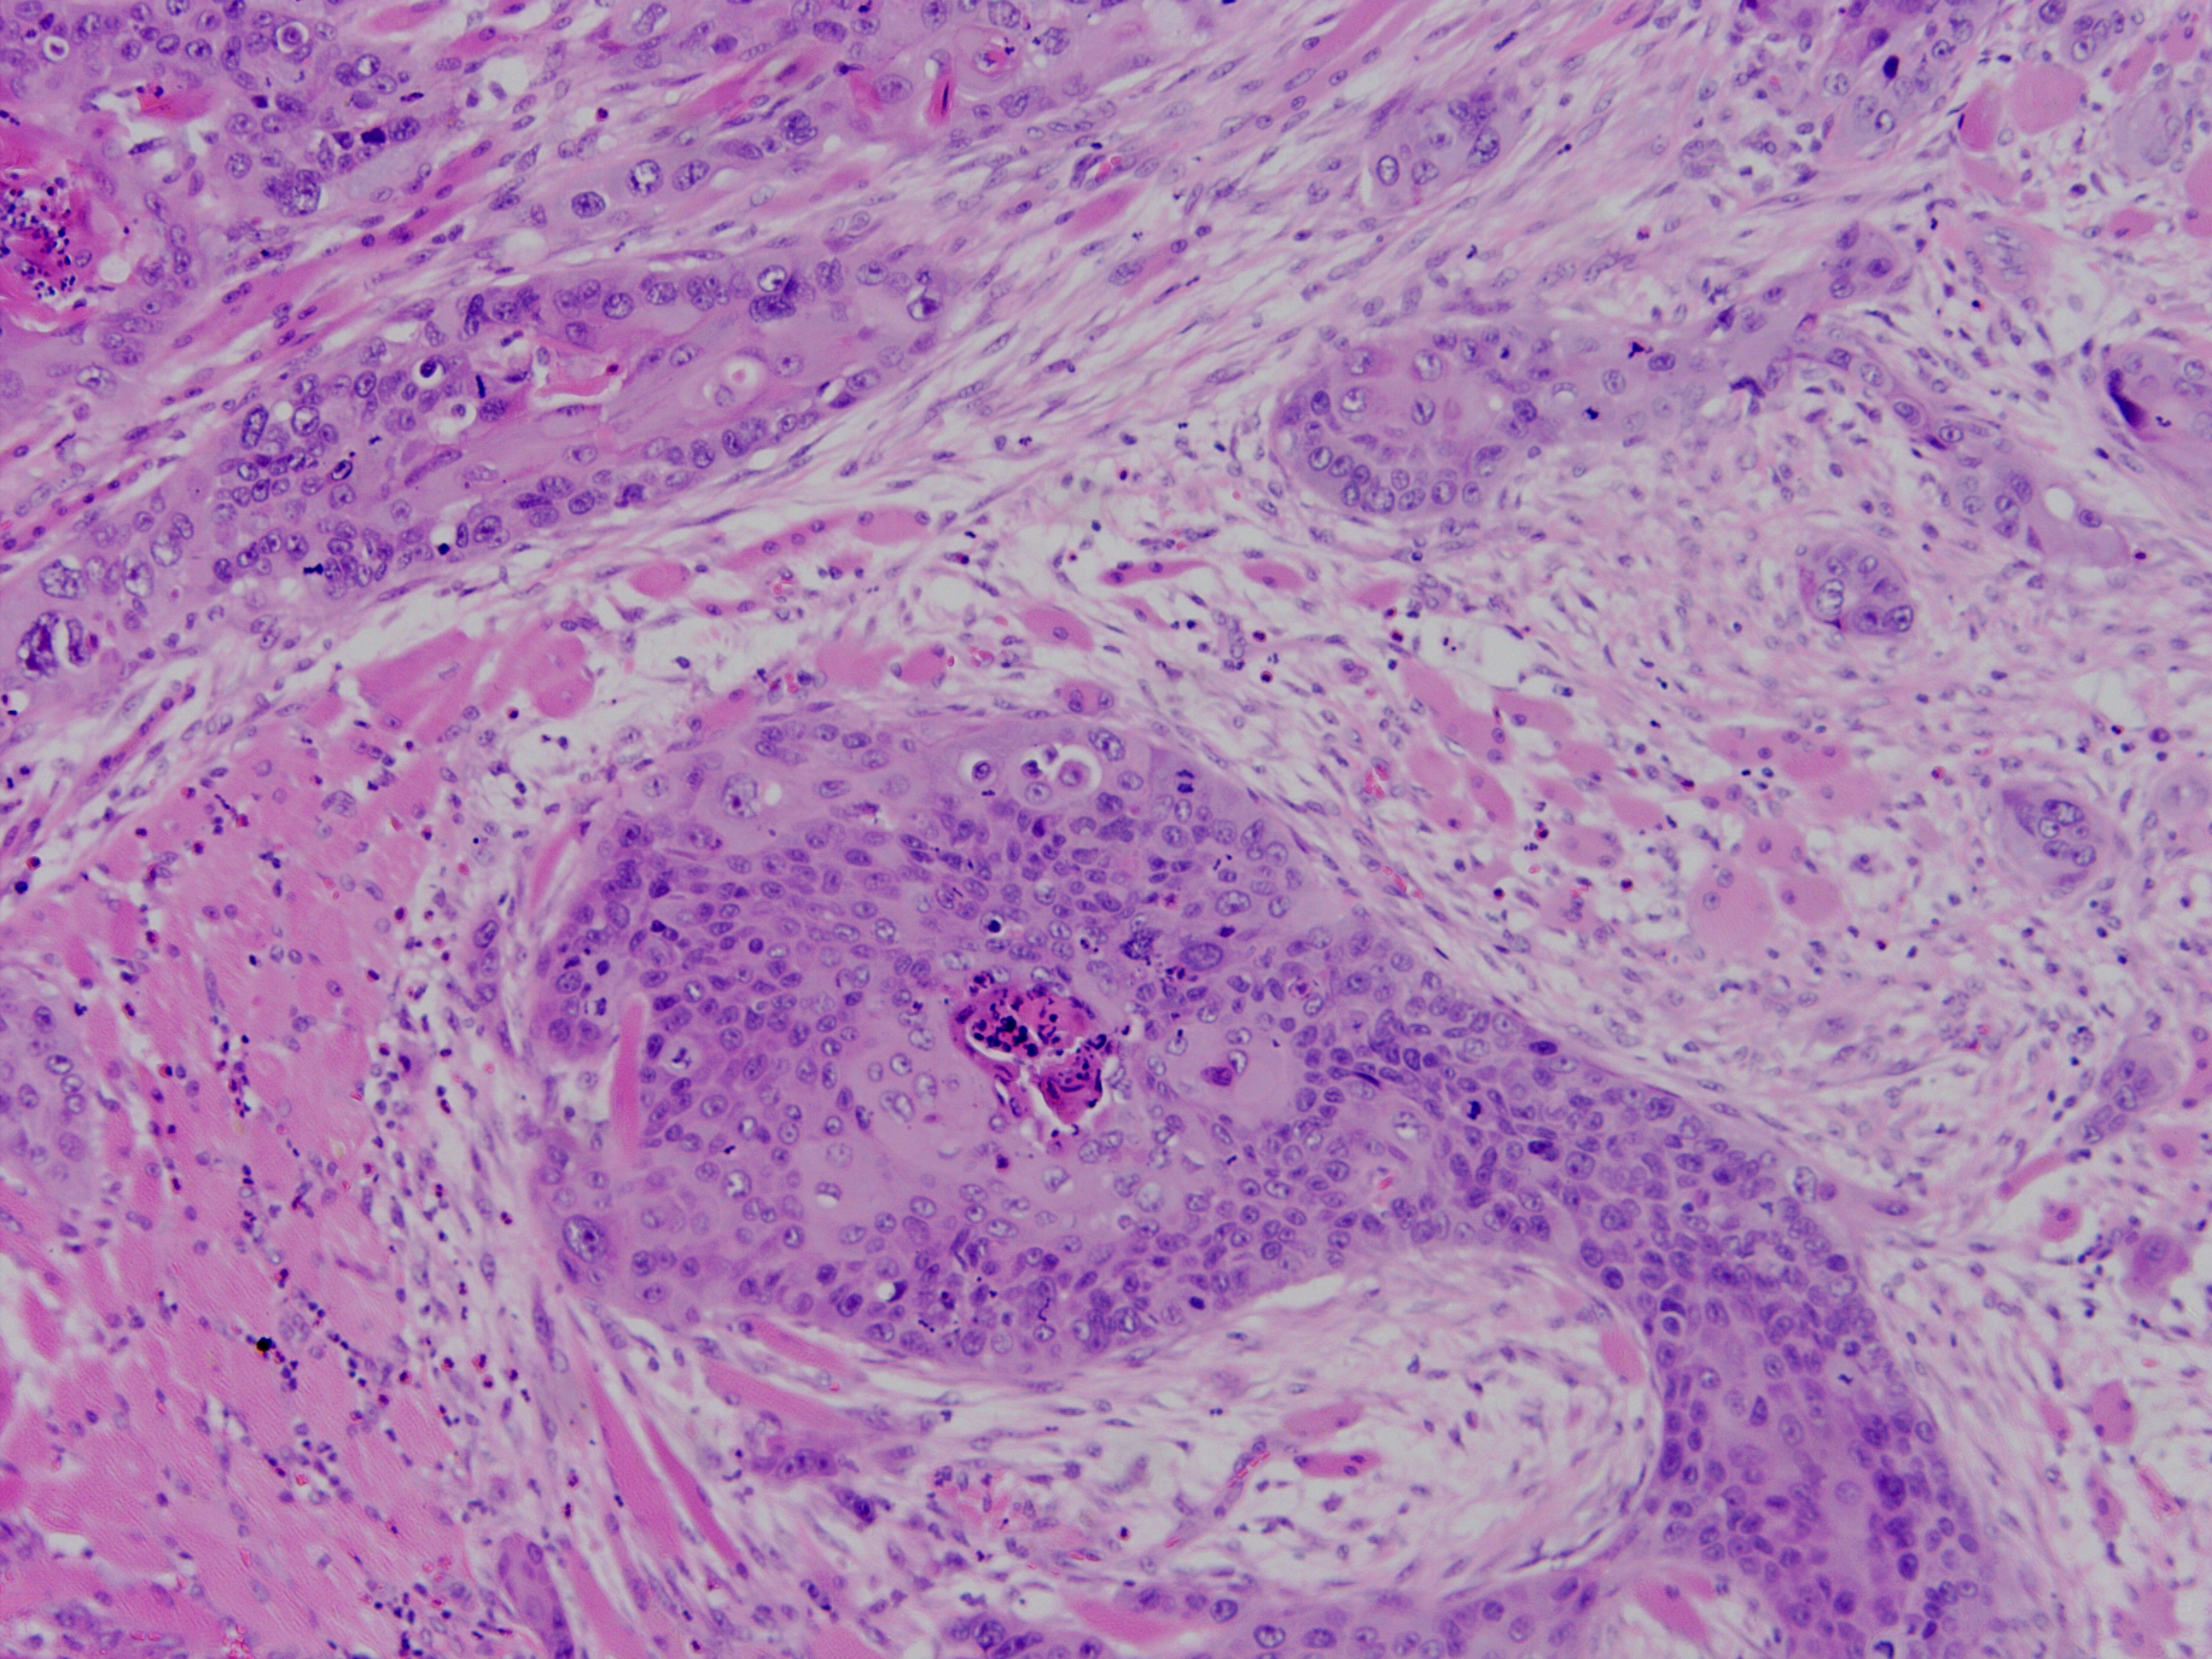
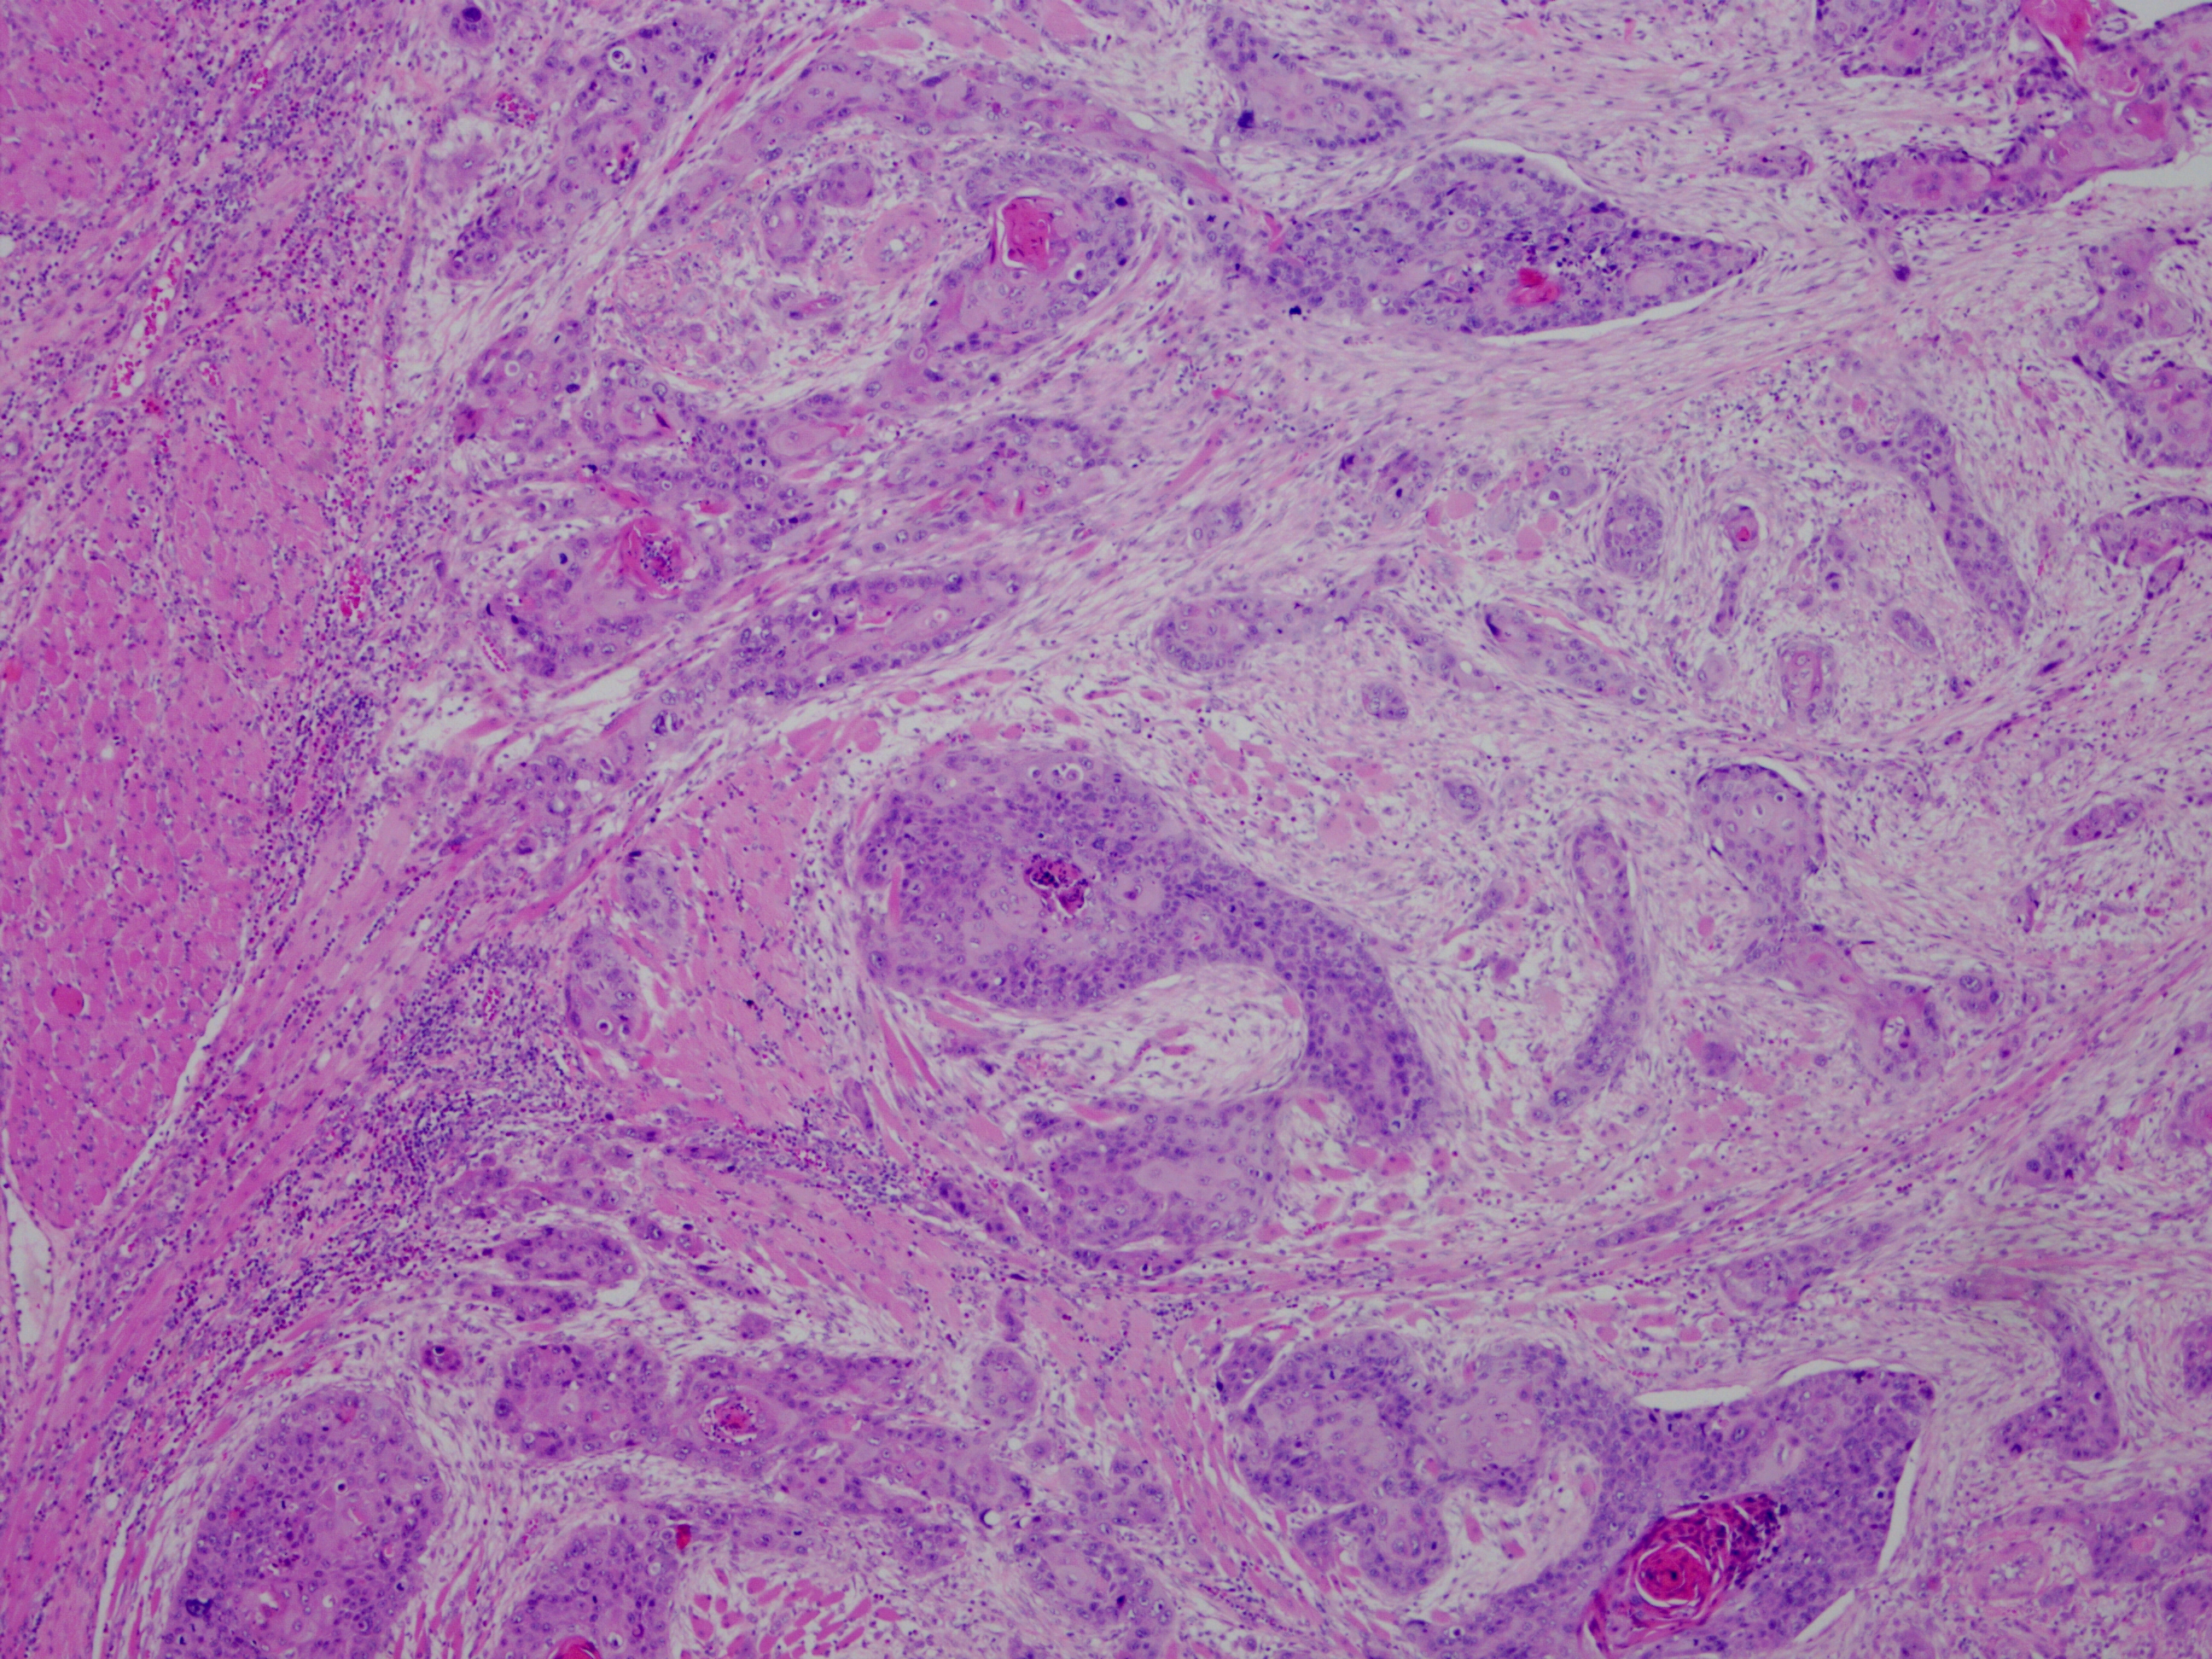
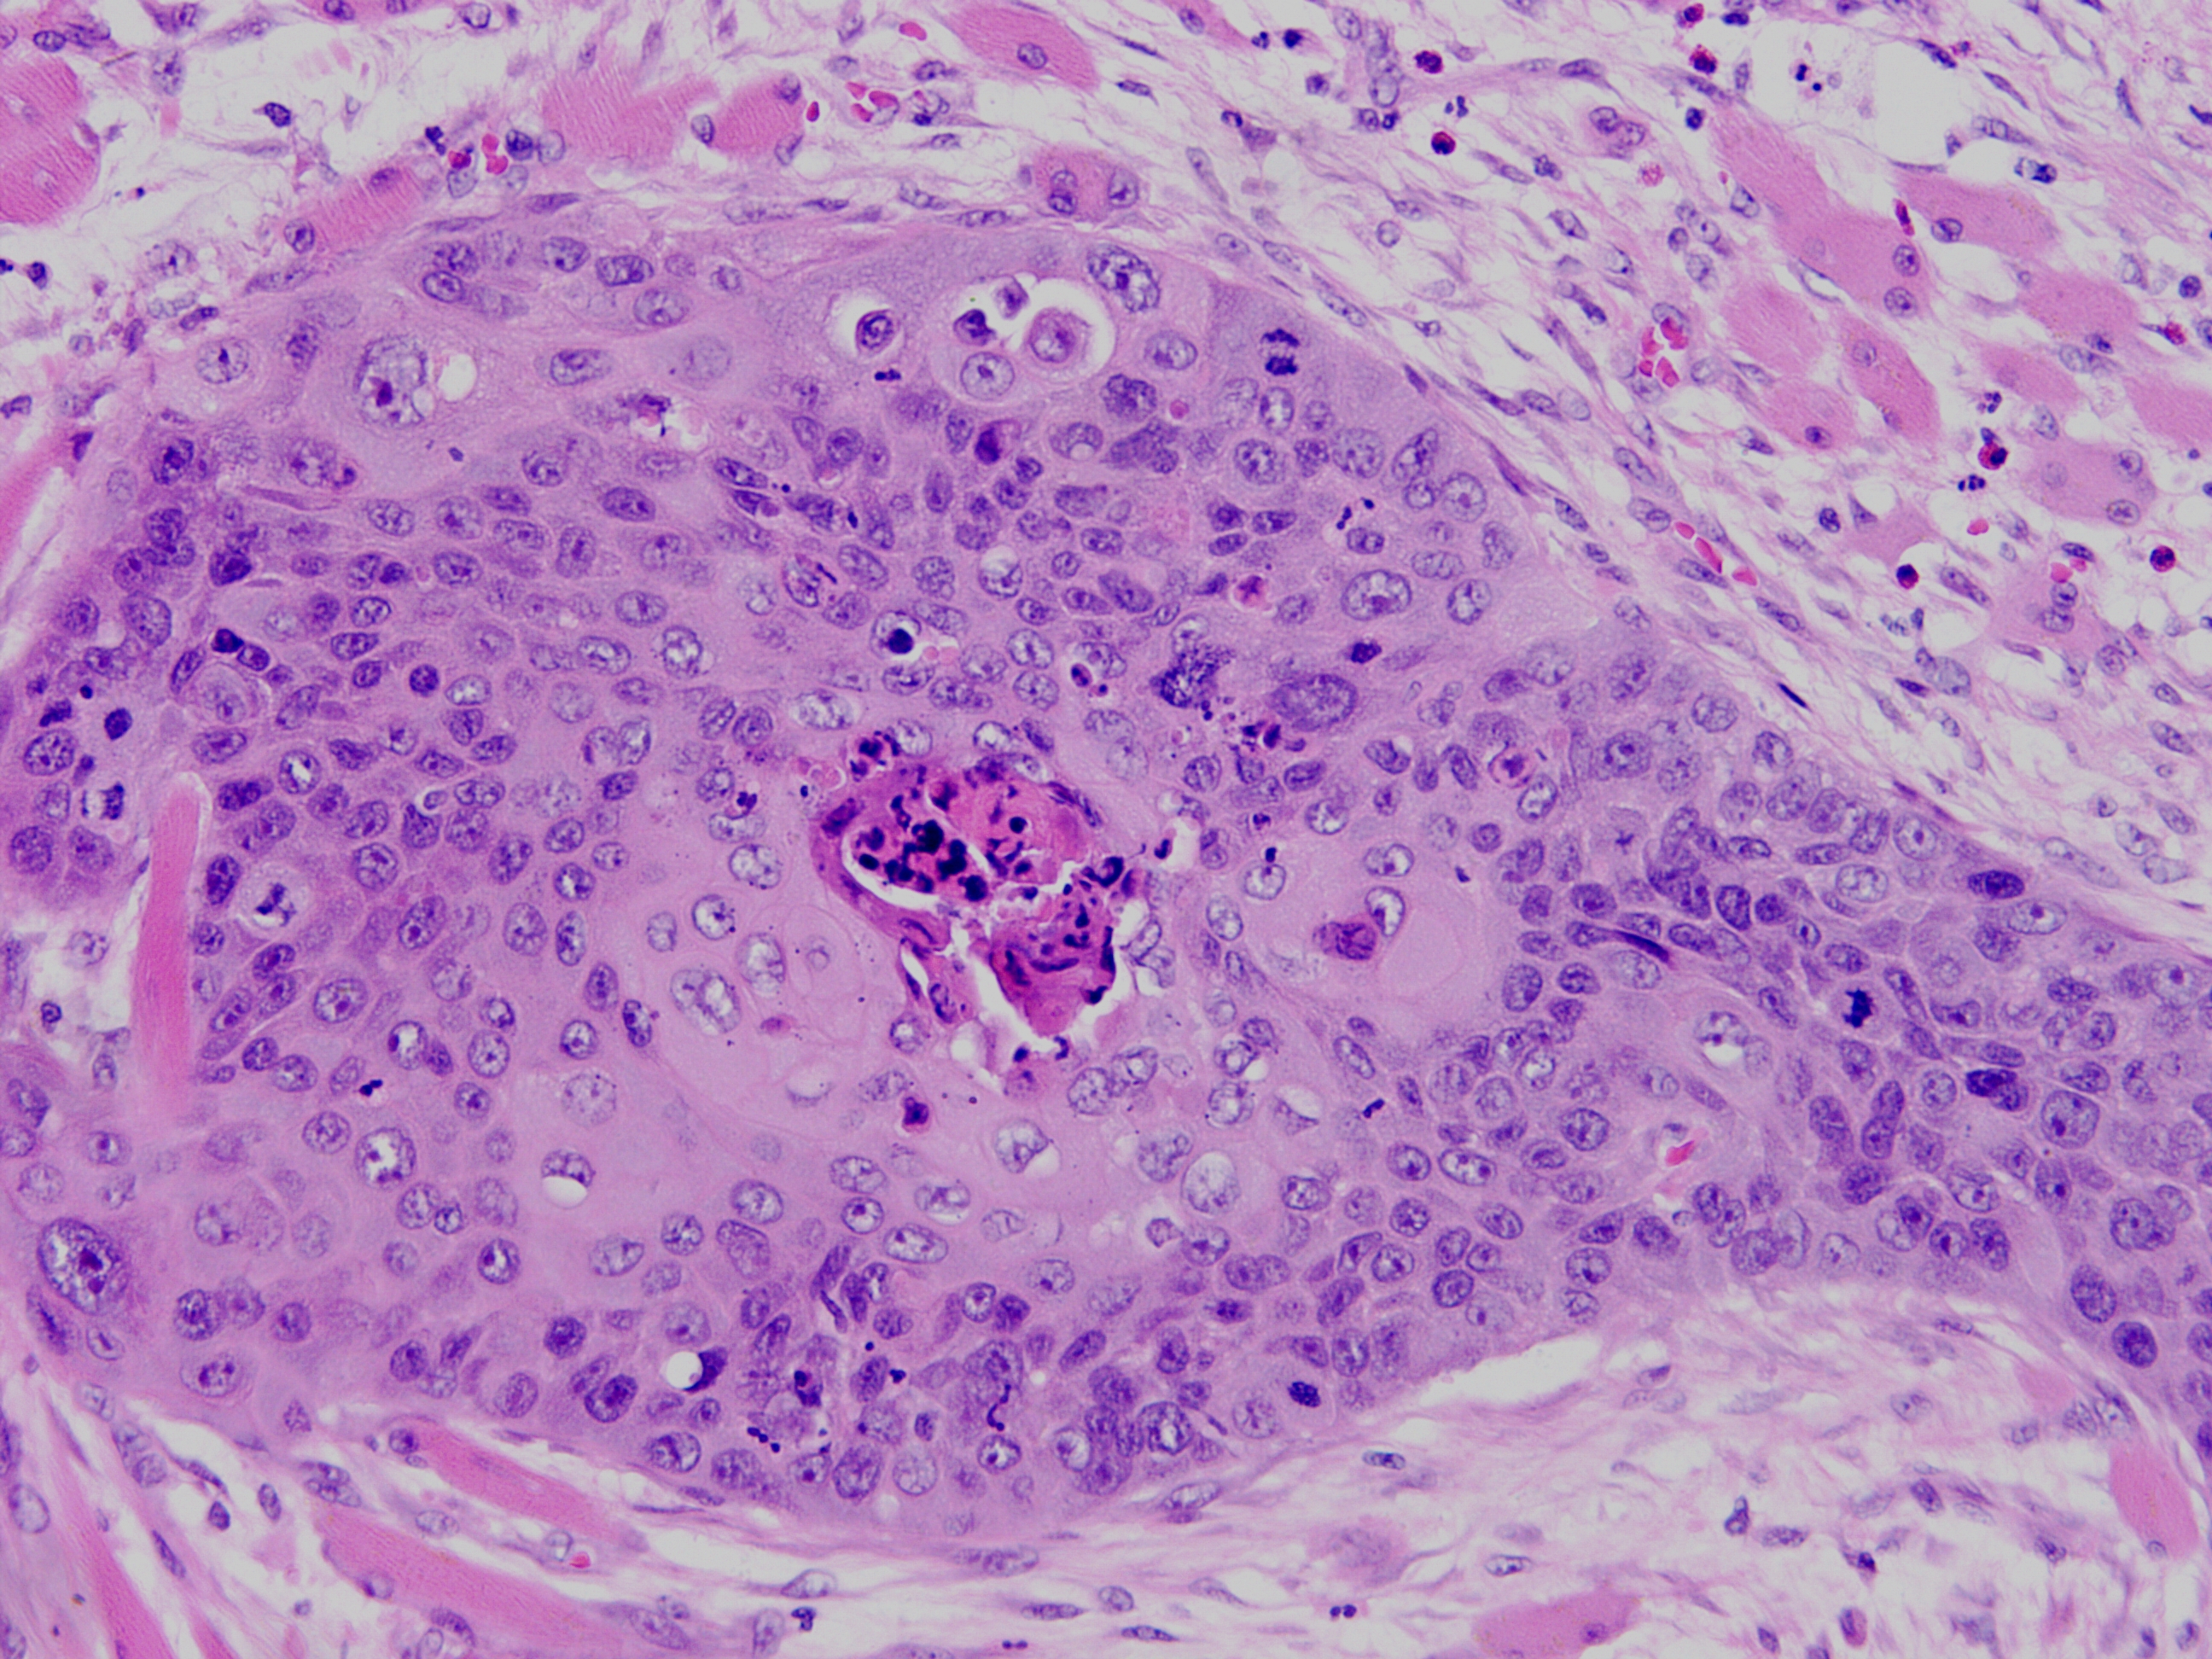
Three views of one area using 10x, 4x and 20x objectives, in that order: a lesion removed from the tongue, stained with H&E, showing the central part of the tumor.
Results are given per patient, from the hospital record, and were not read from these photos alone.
The tumor was diagnosed as moderately differentiated oral squamous cell carcinoma. There is no record of perineural invasion, vascular invasion or lymph node metastasis. The record gives the surgical margin as negative.